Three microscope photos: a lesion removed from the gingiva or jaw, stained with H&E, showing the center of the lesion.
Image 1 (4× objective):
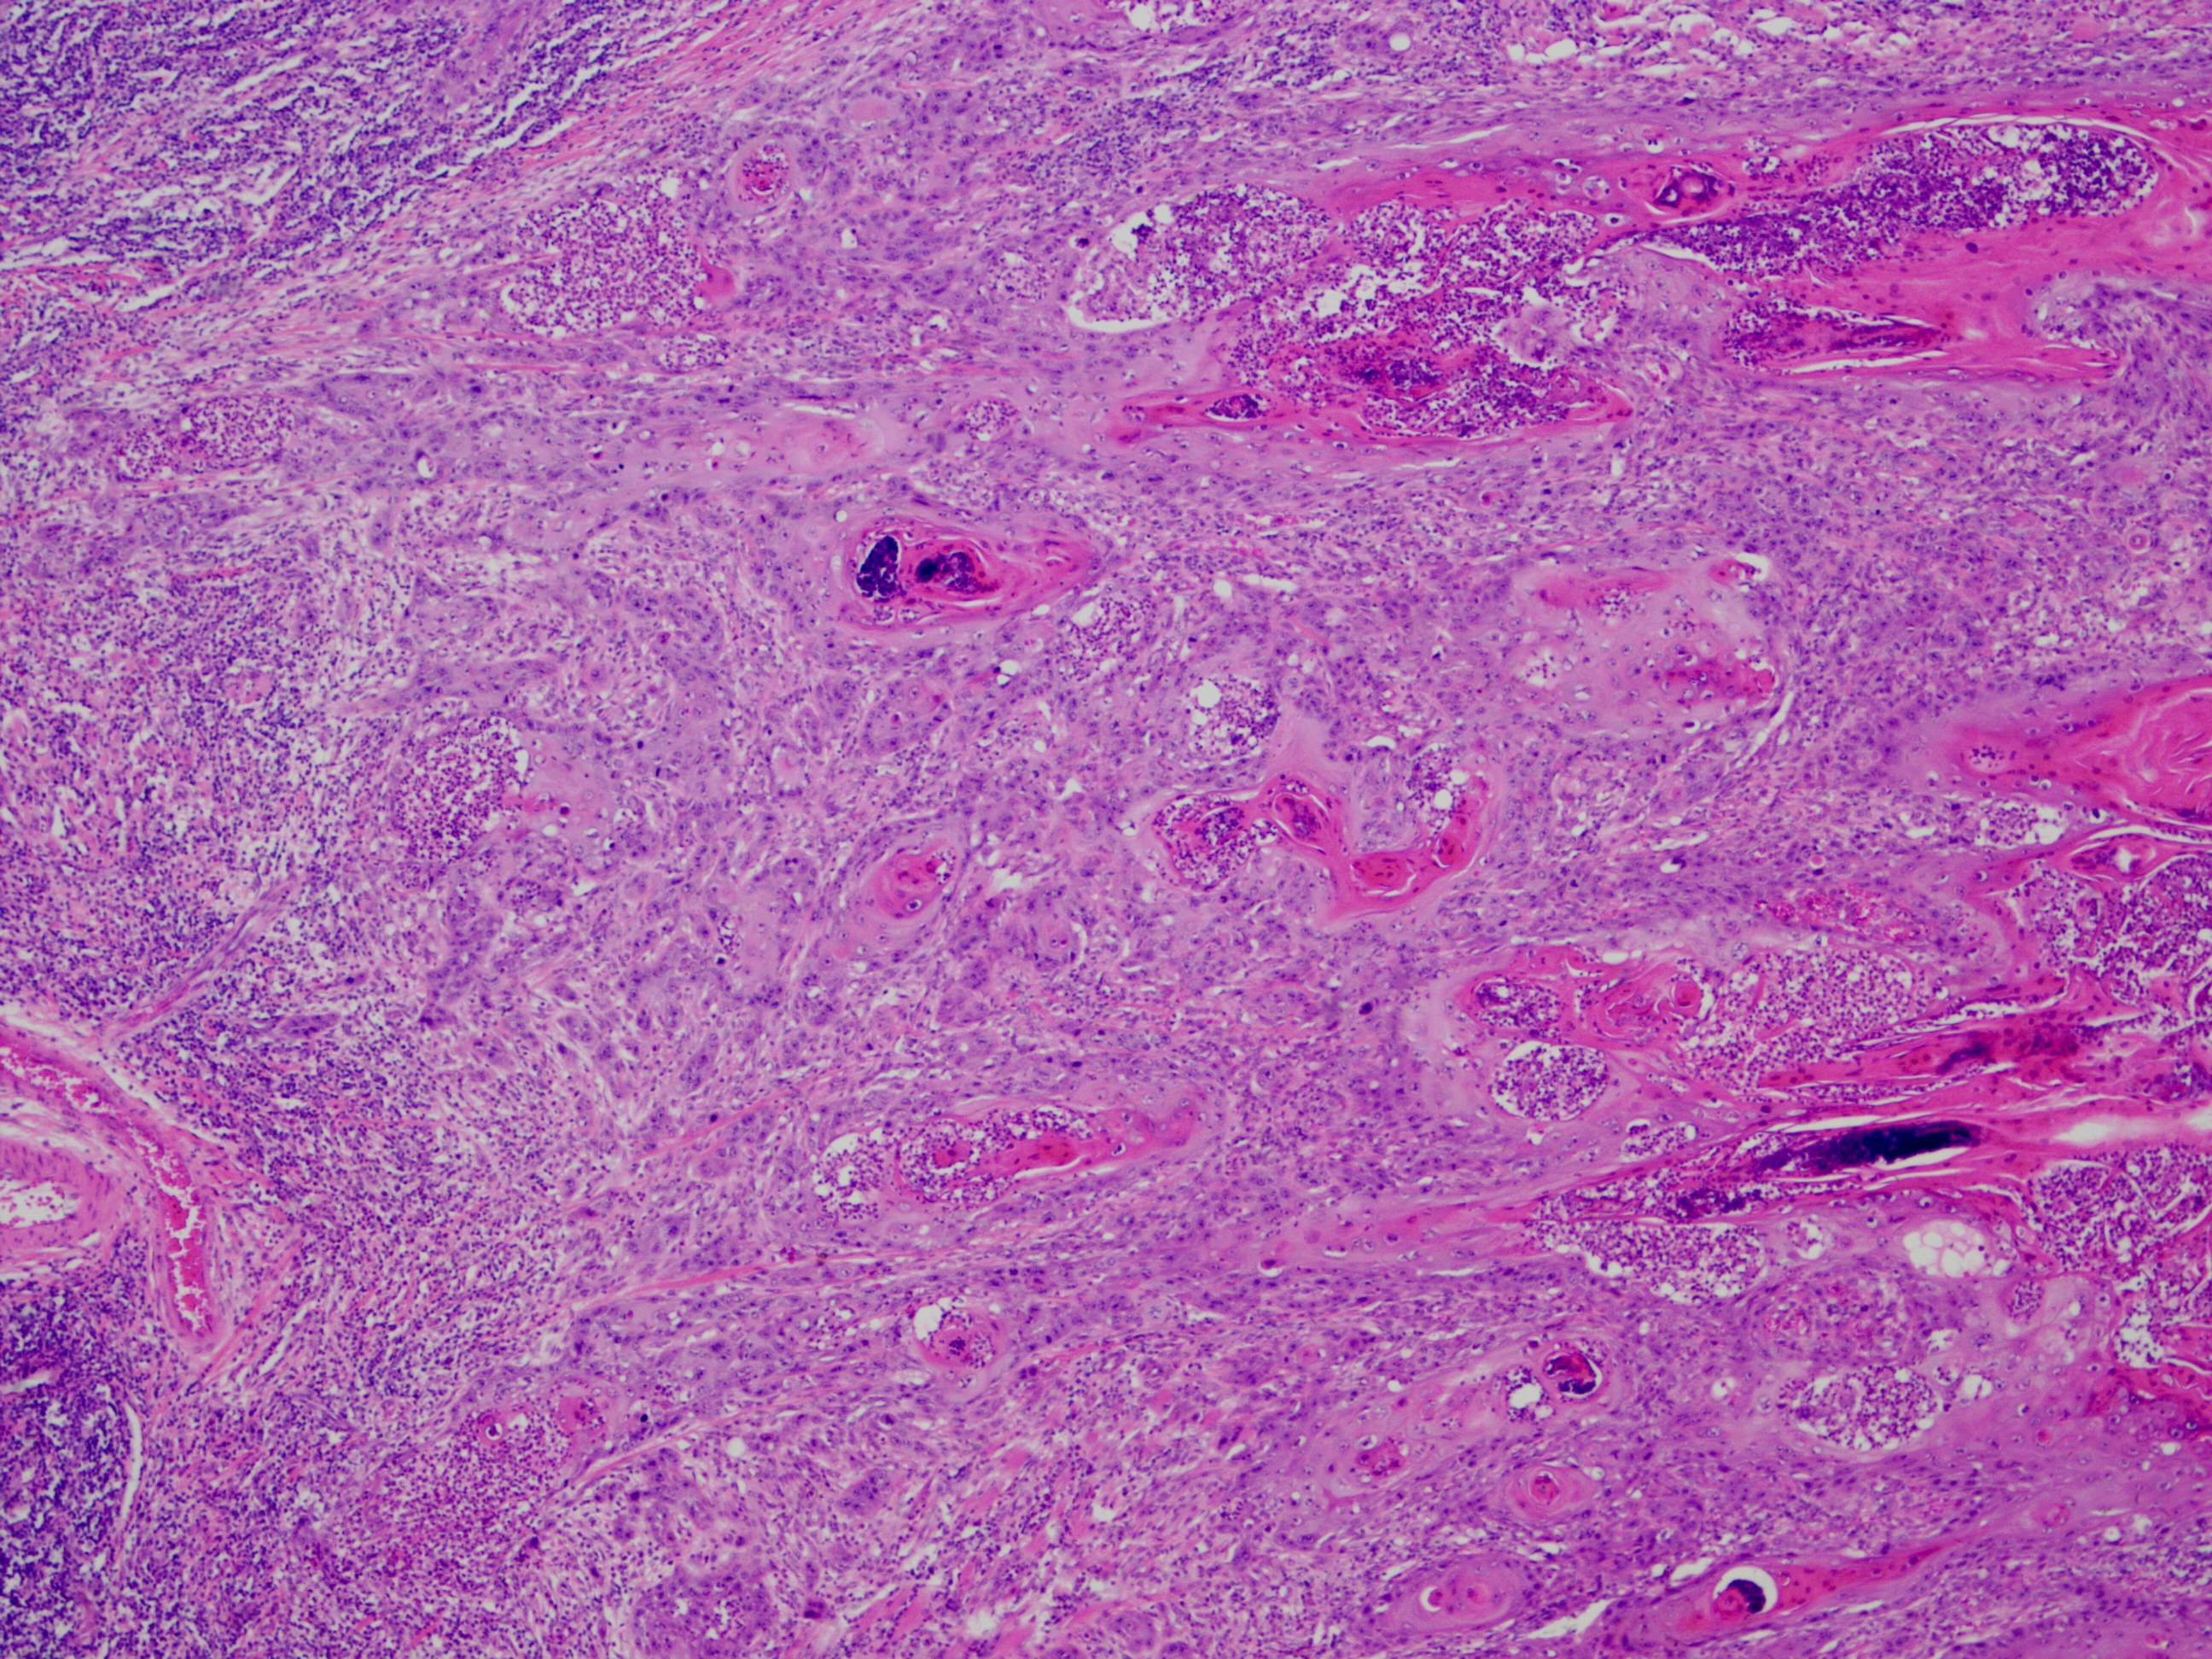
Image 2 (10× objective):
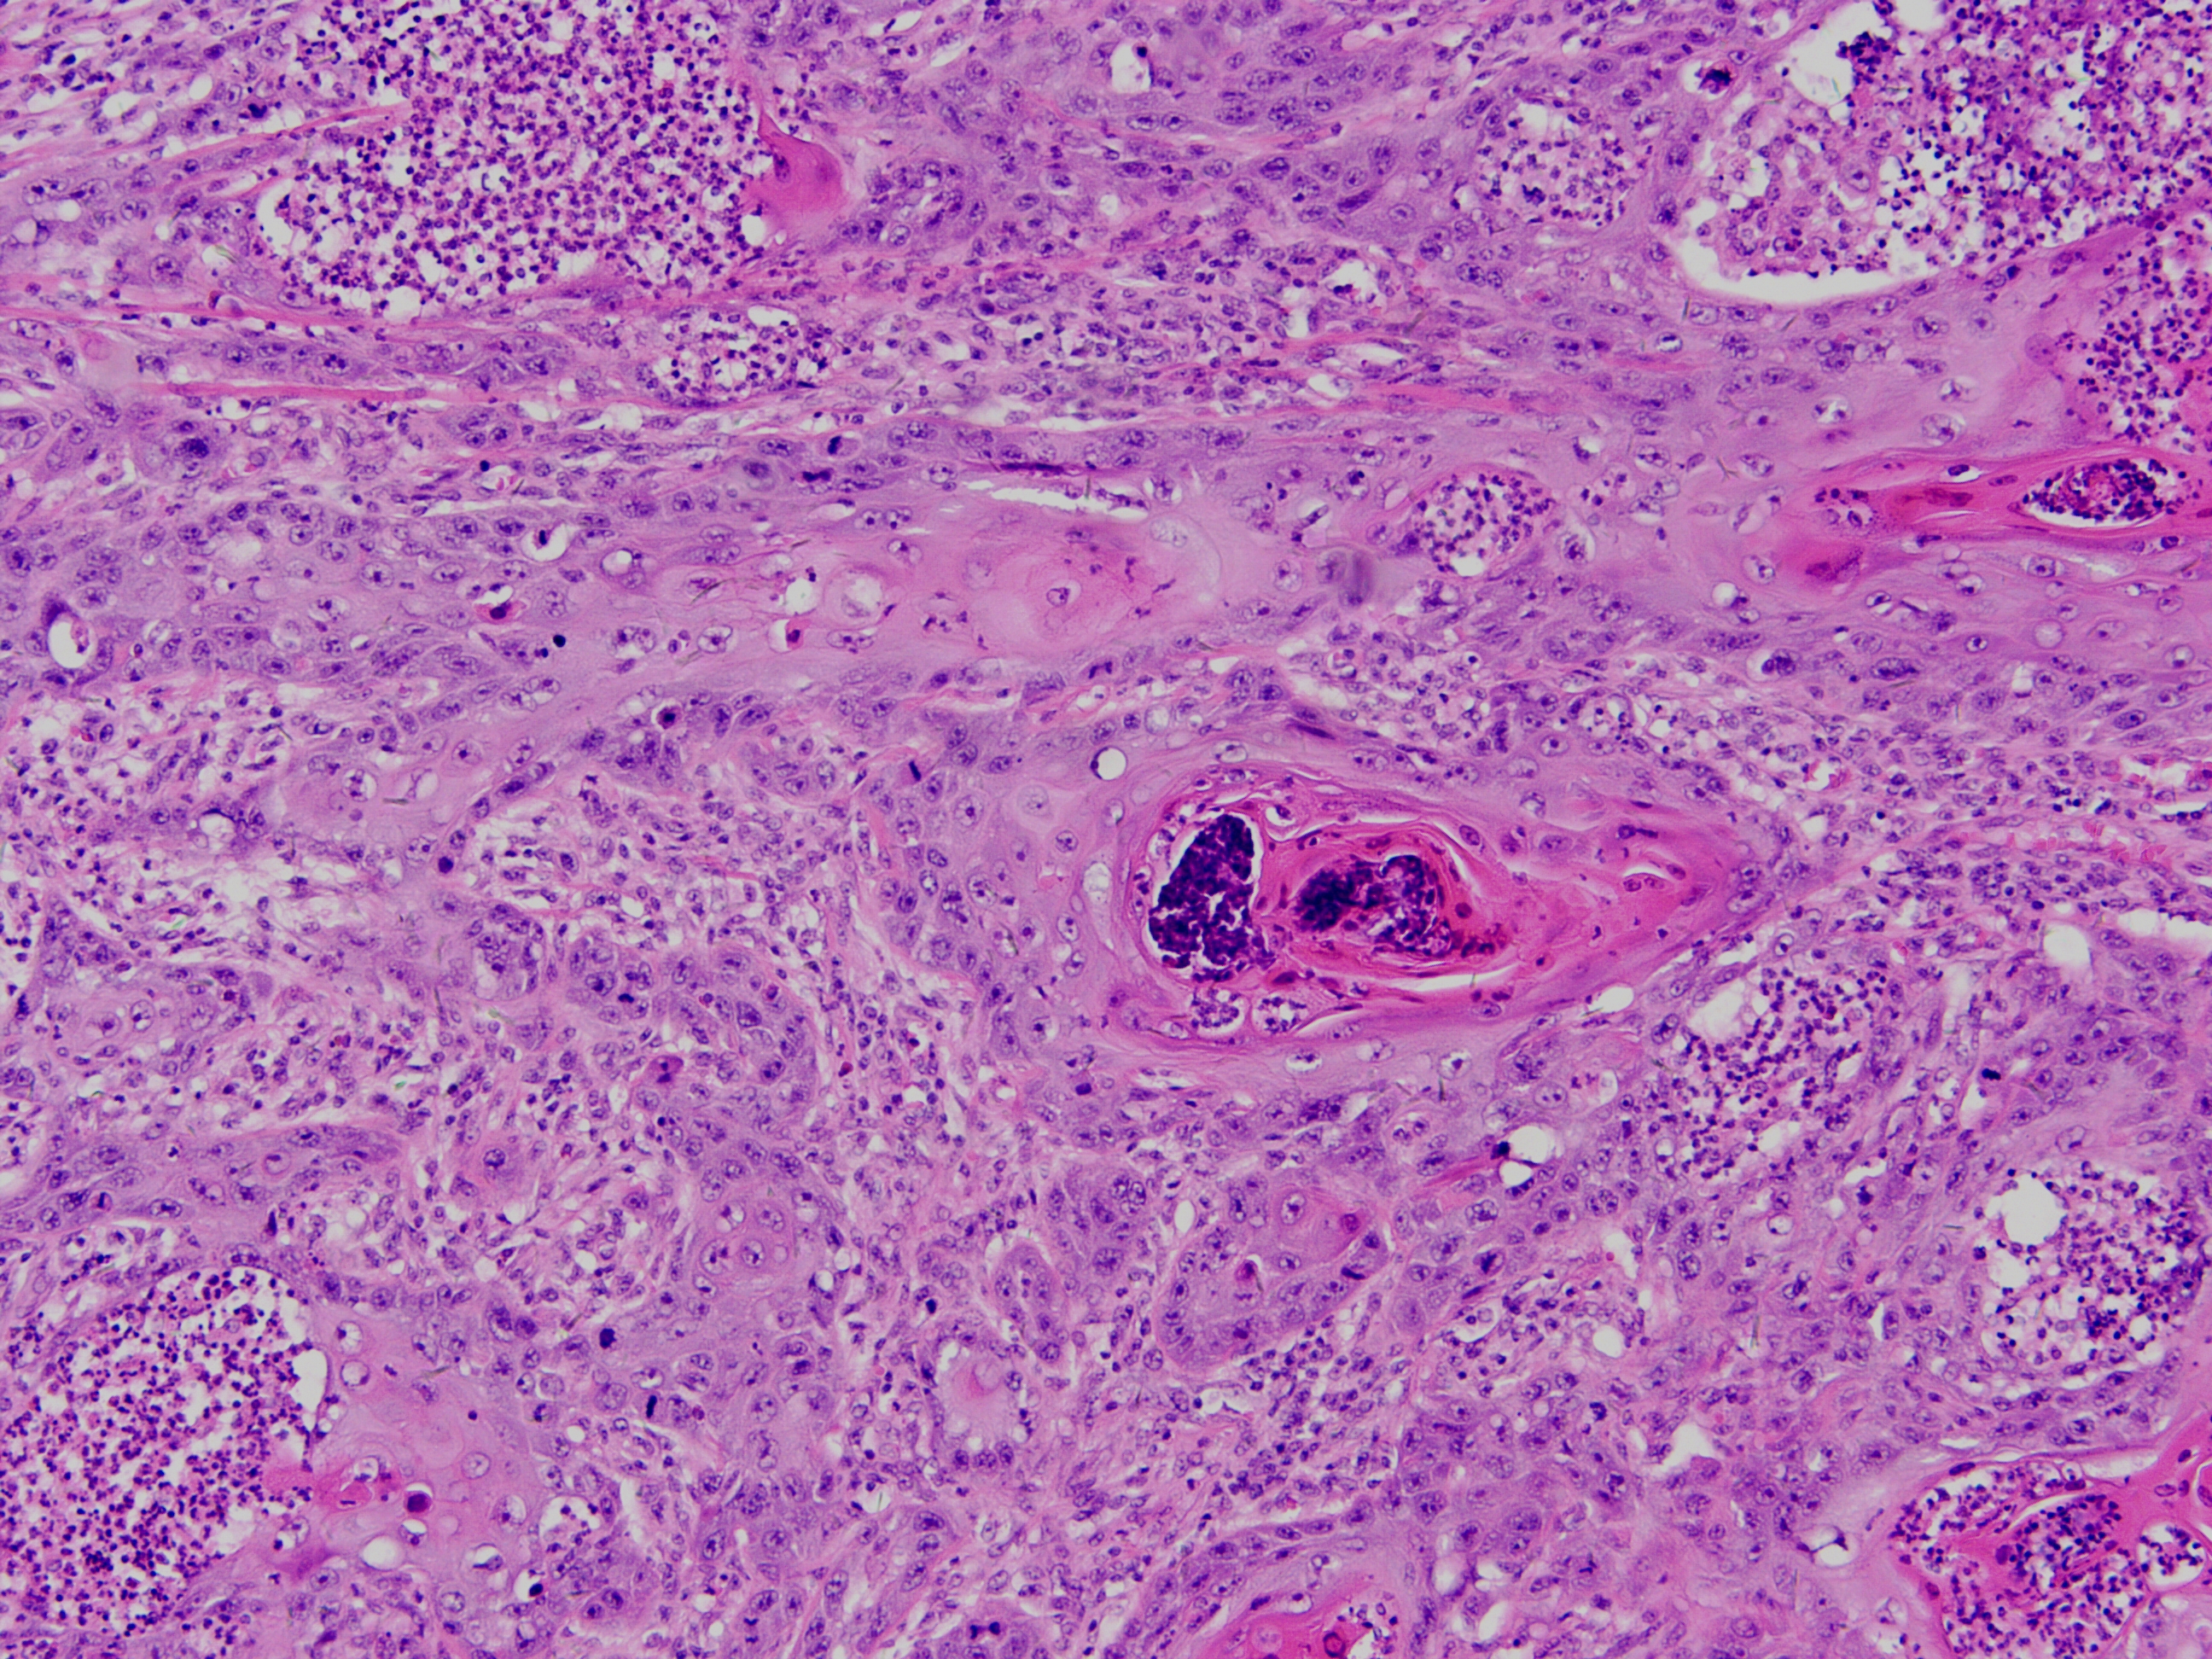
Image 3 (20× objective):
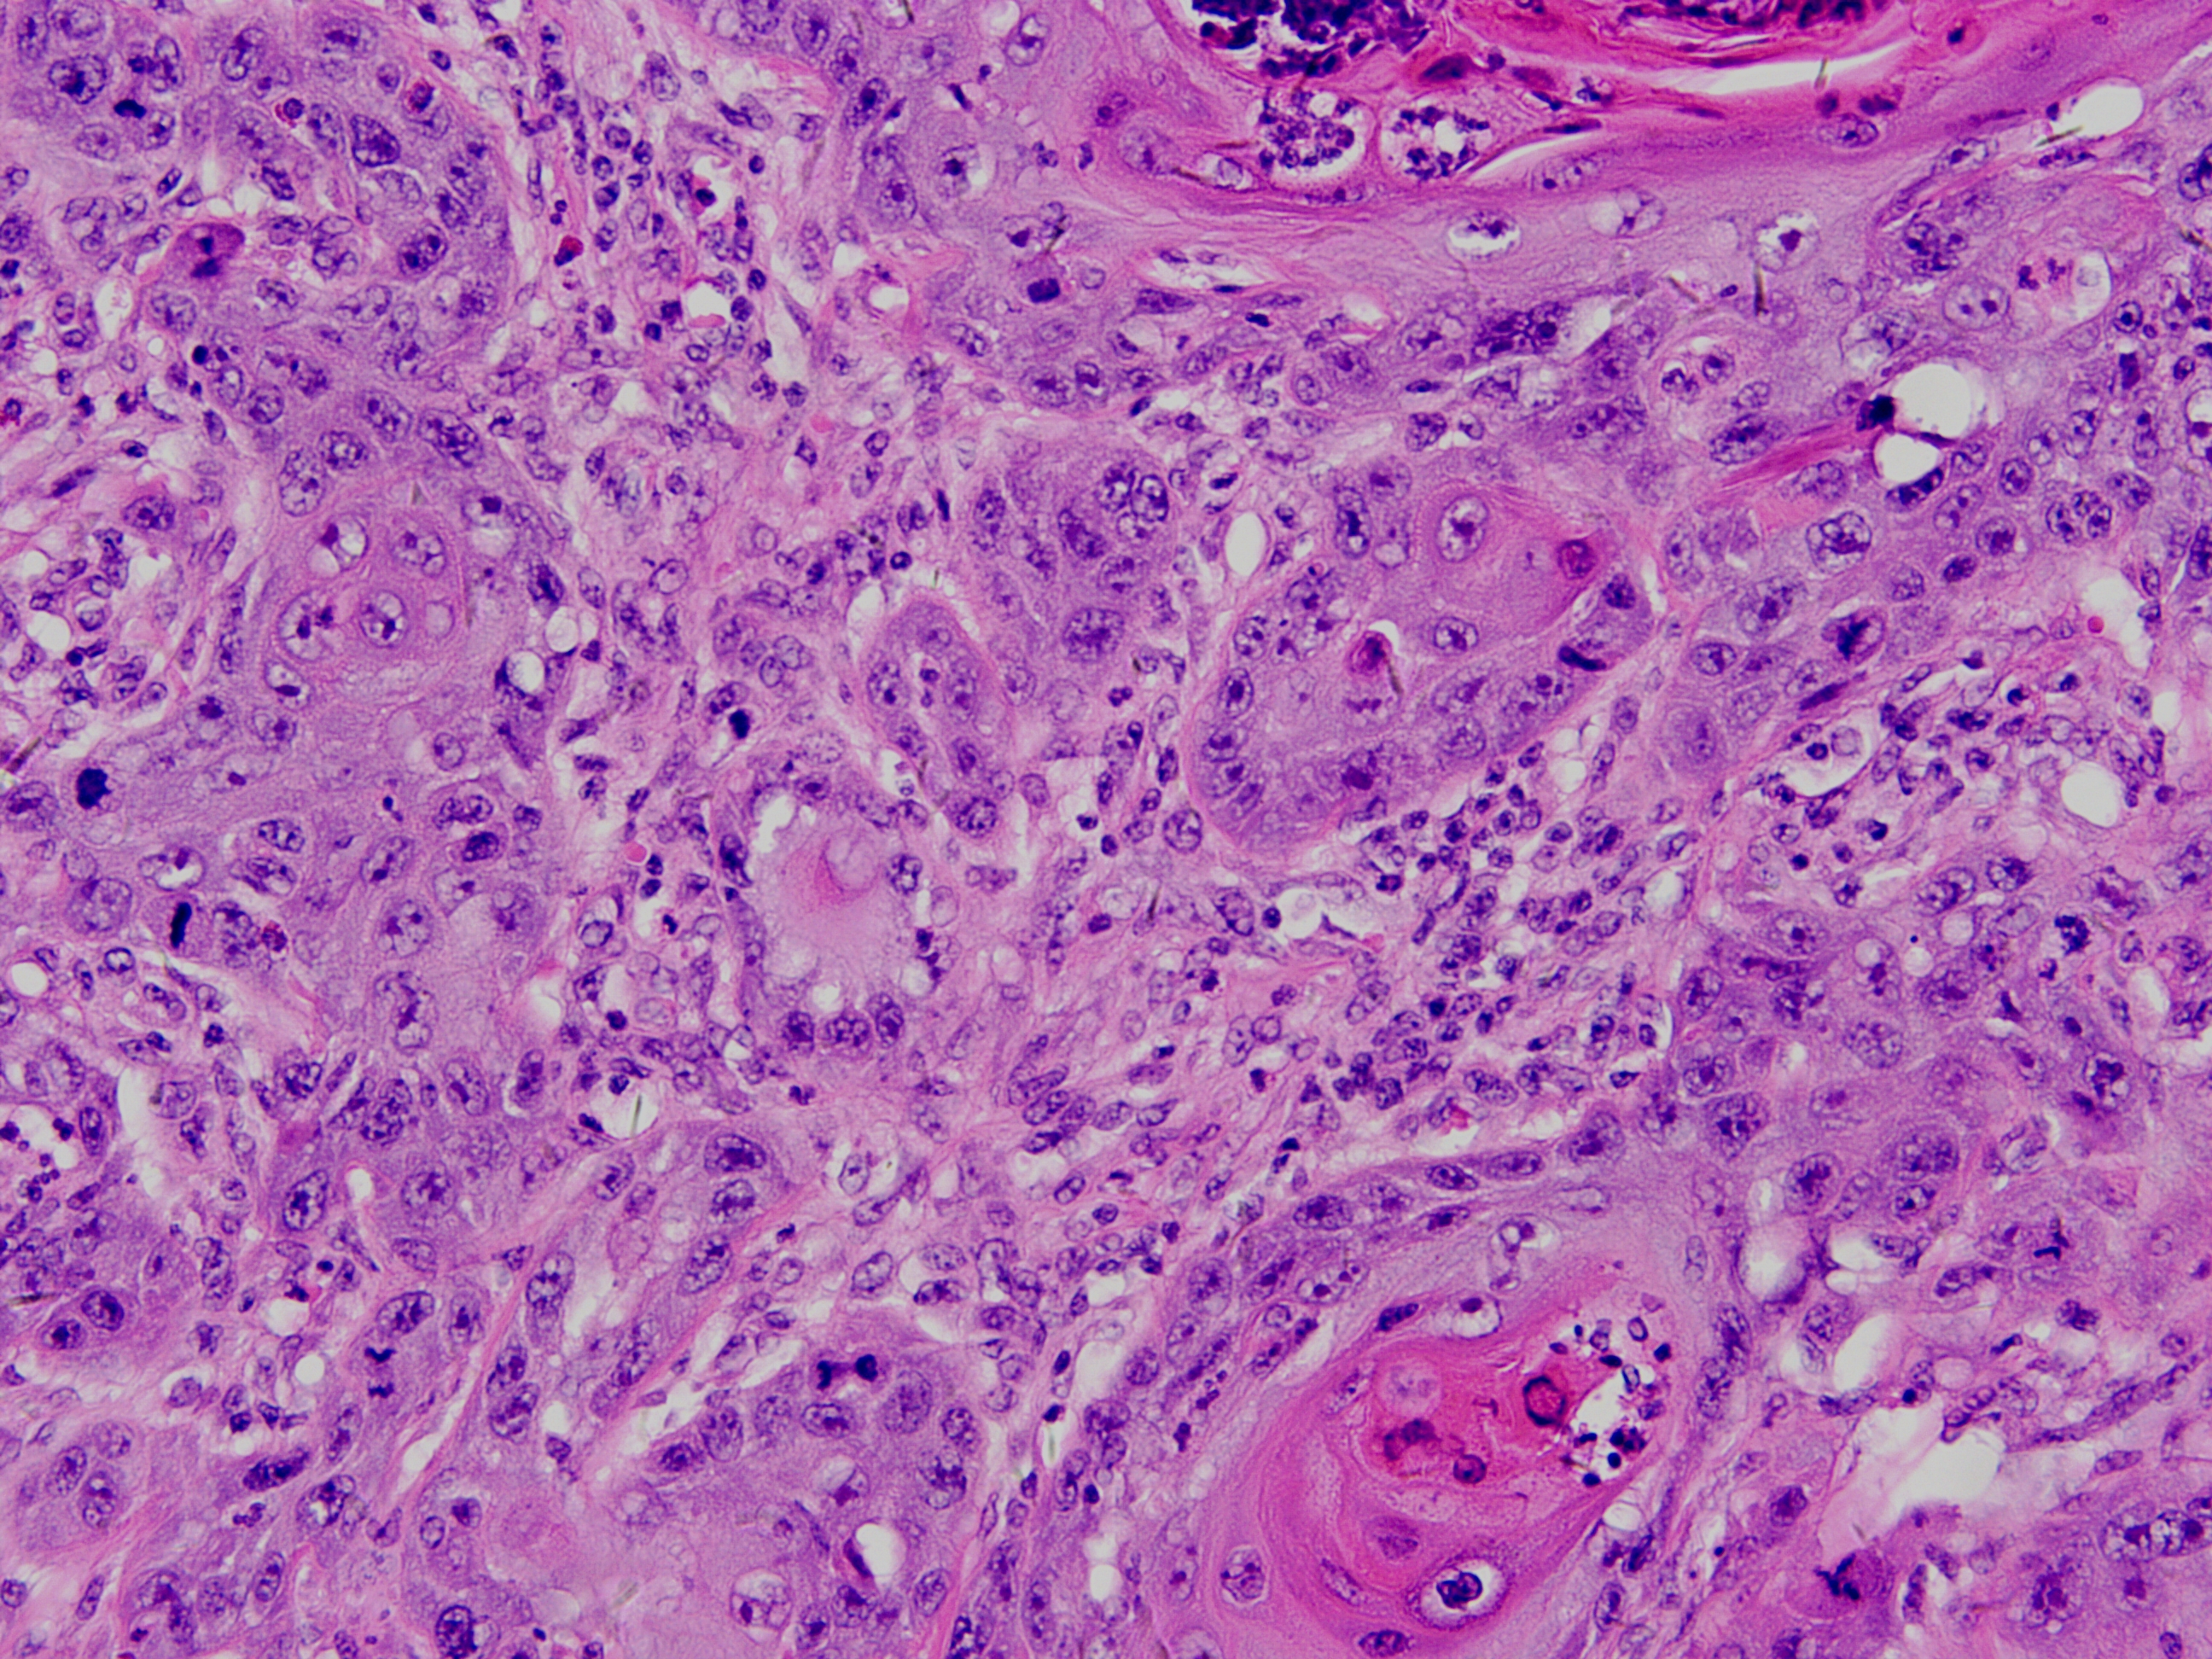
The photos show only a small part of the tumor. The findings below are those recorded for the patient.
{"diagnosis": "oral squamous cell carcinoma", "differentiation": "moderately differentiated", "recorded_in_chart": {"perineural_invasion": false, "vascular_invasion": false, "lymph_node_metastasis": false, "resection_margin": "negative"}}